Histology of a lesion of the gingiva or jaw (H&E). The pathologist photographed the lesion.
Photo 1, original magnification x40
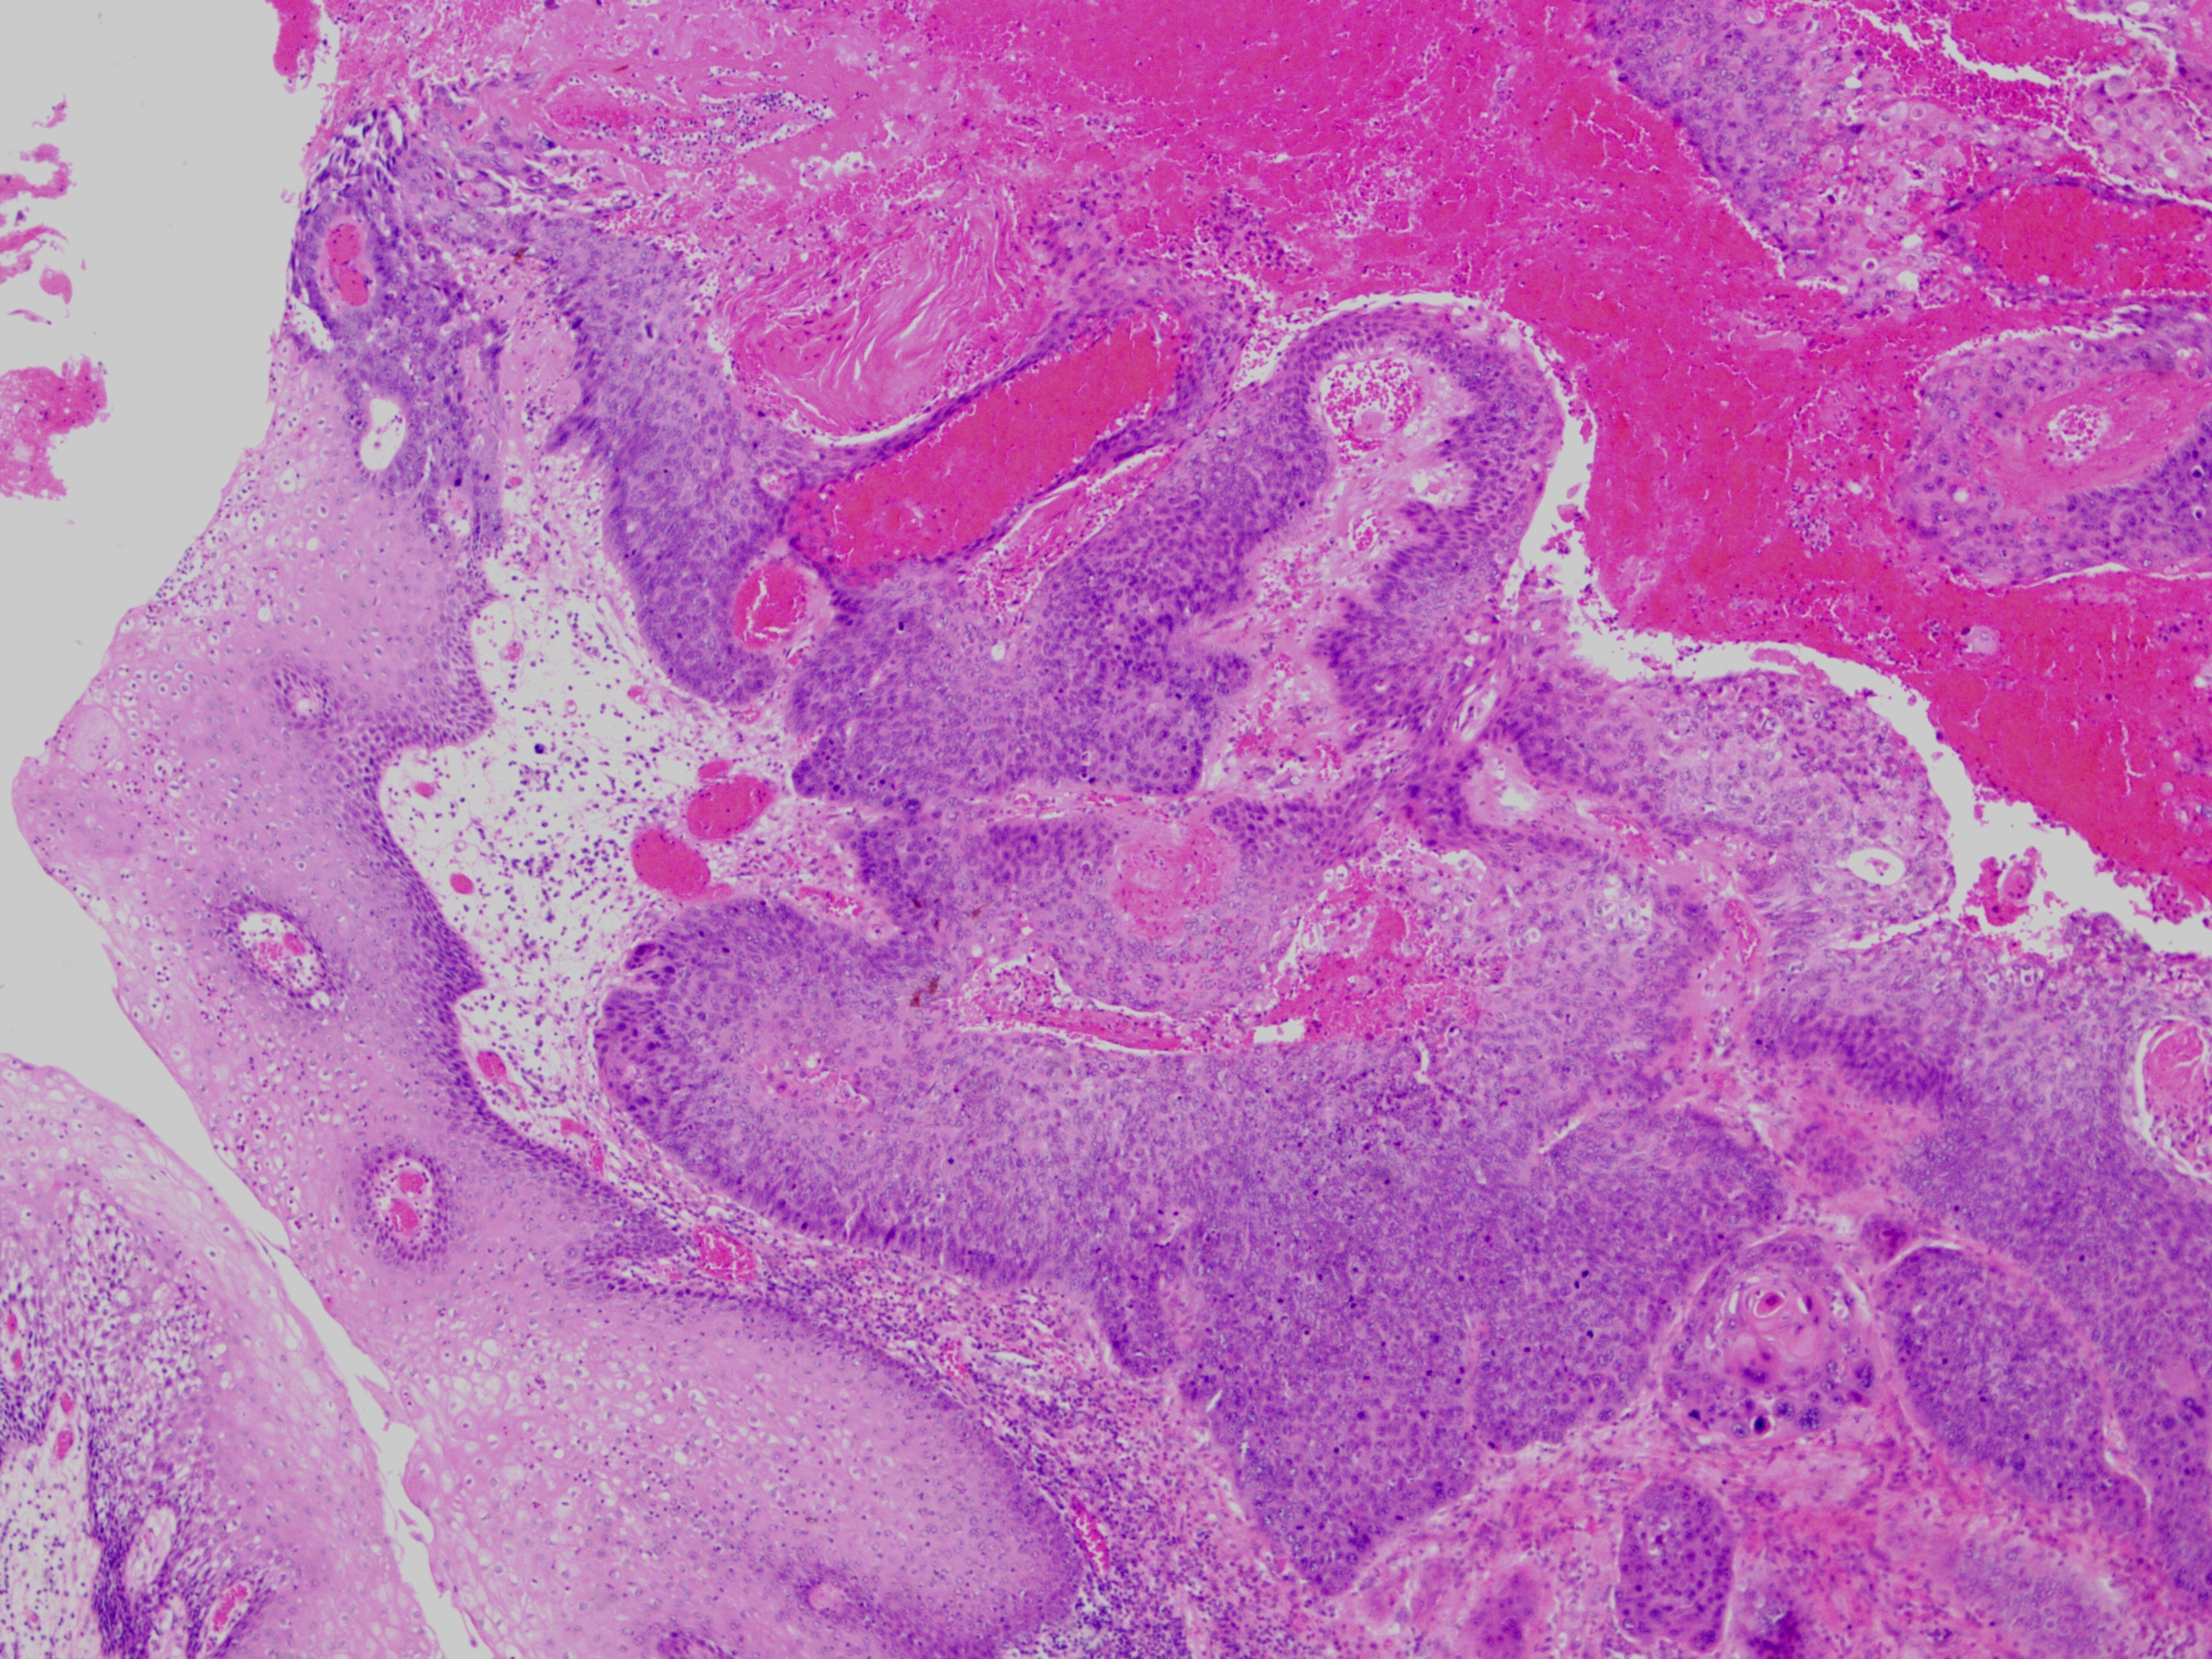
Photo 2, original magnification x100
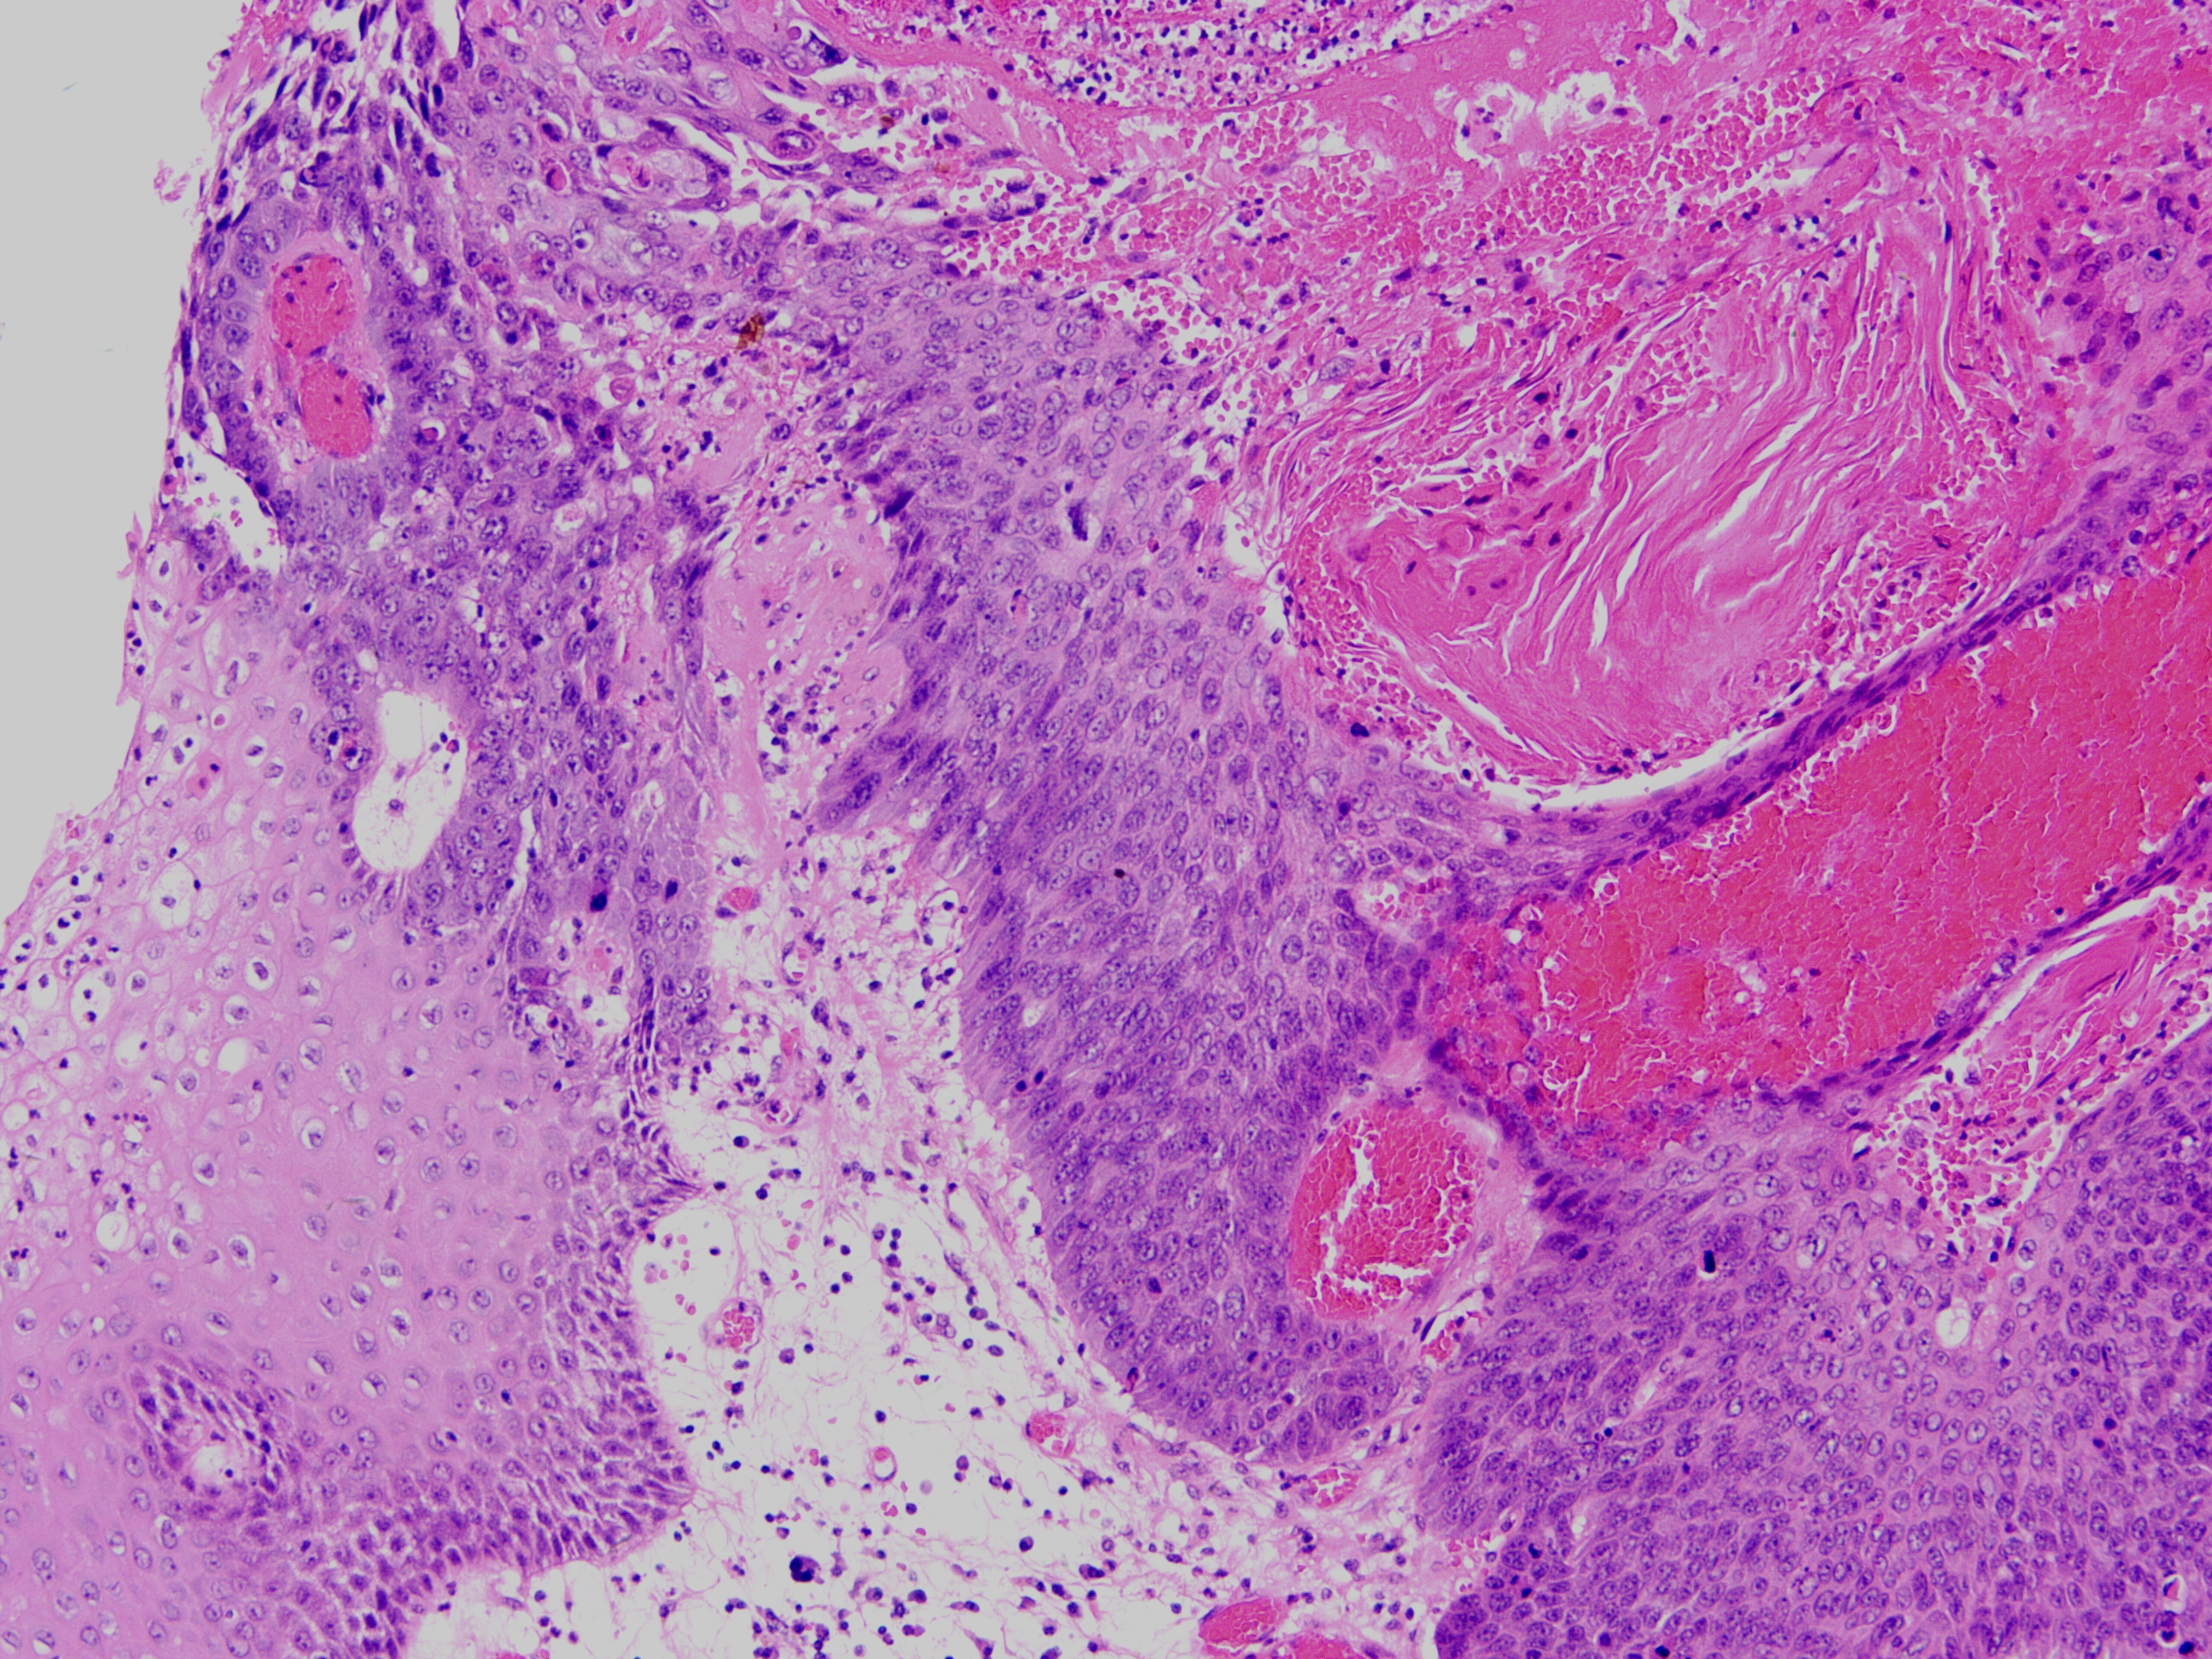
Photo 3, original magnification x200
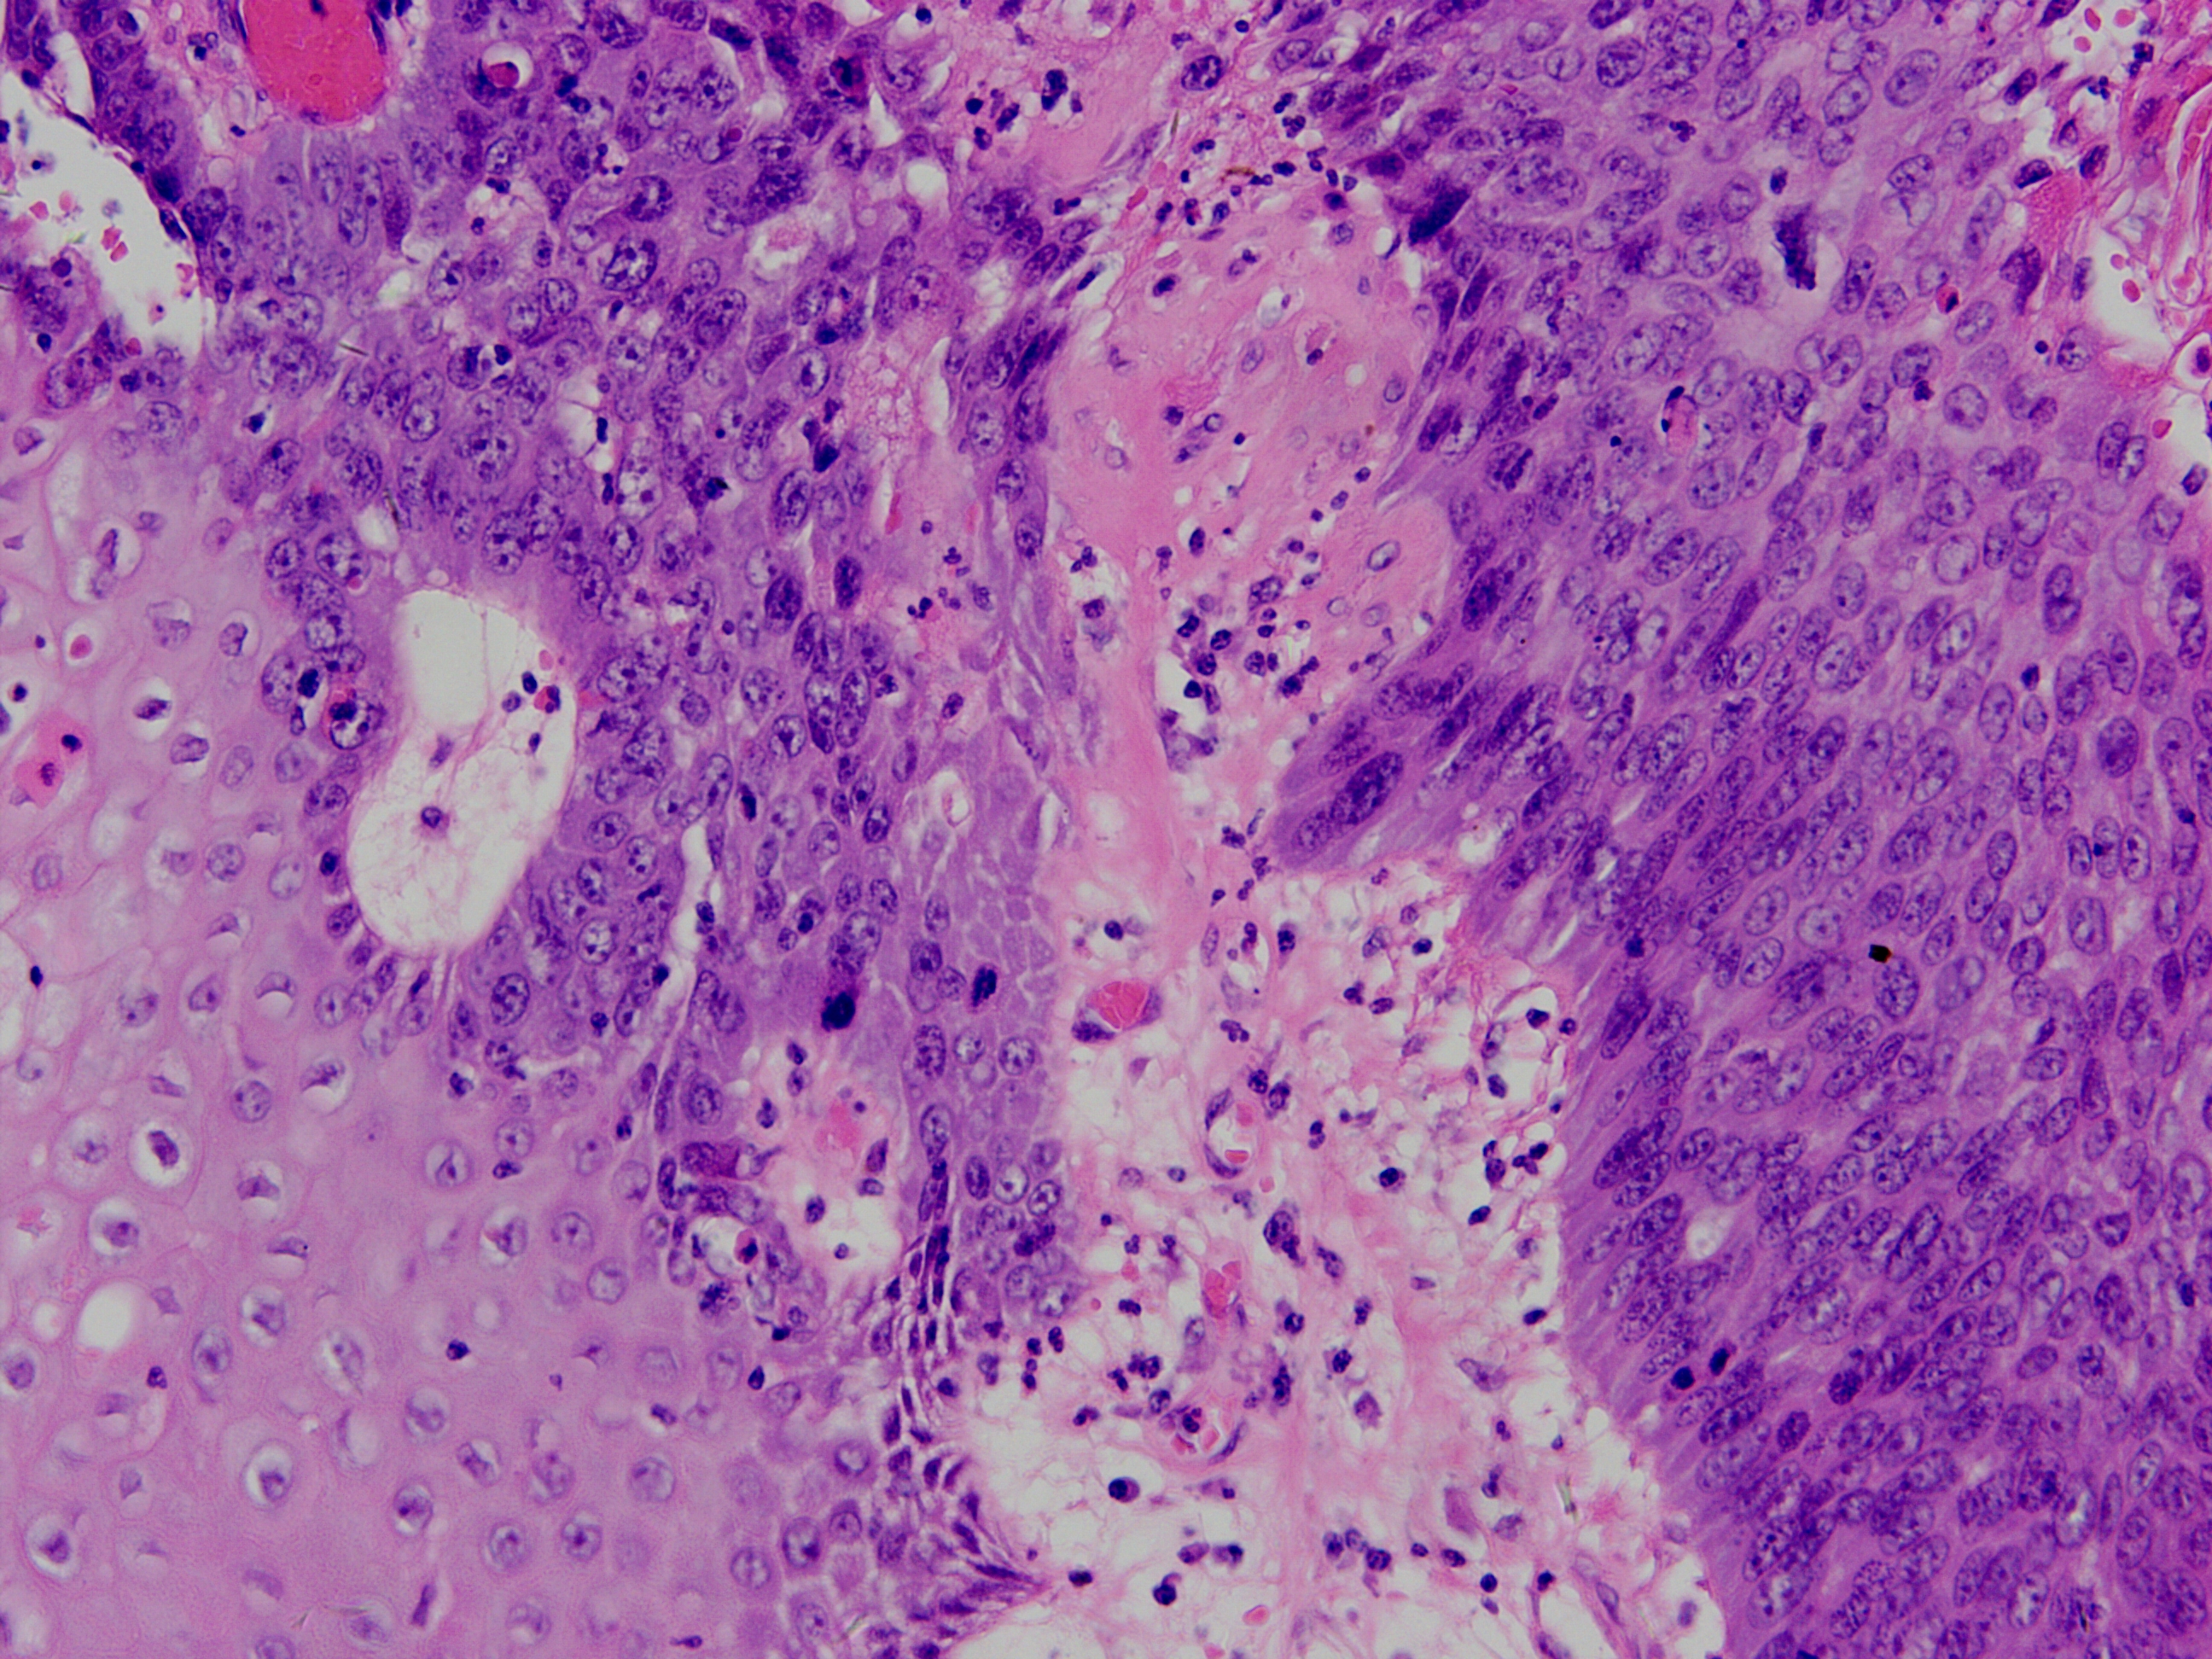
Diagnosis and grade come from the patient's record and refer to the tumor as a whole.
Pathology gave a diagnosis of moderately differentiated oral squamous cell carcinoma.